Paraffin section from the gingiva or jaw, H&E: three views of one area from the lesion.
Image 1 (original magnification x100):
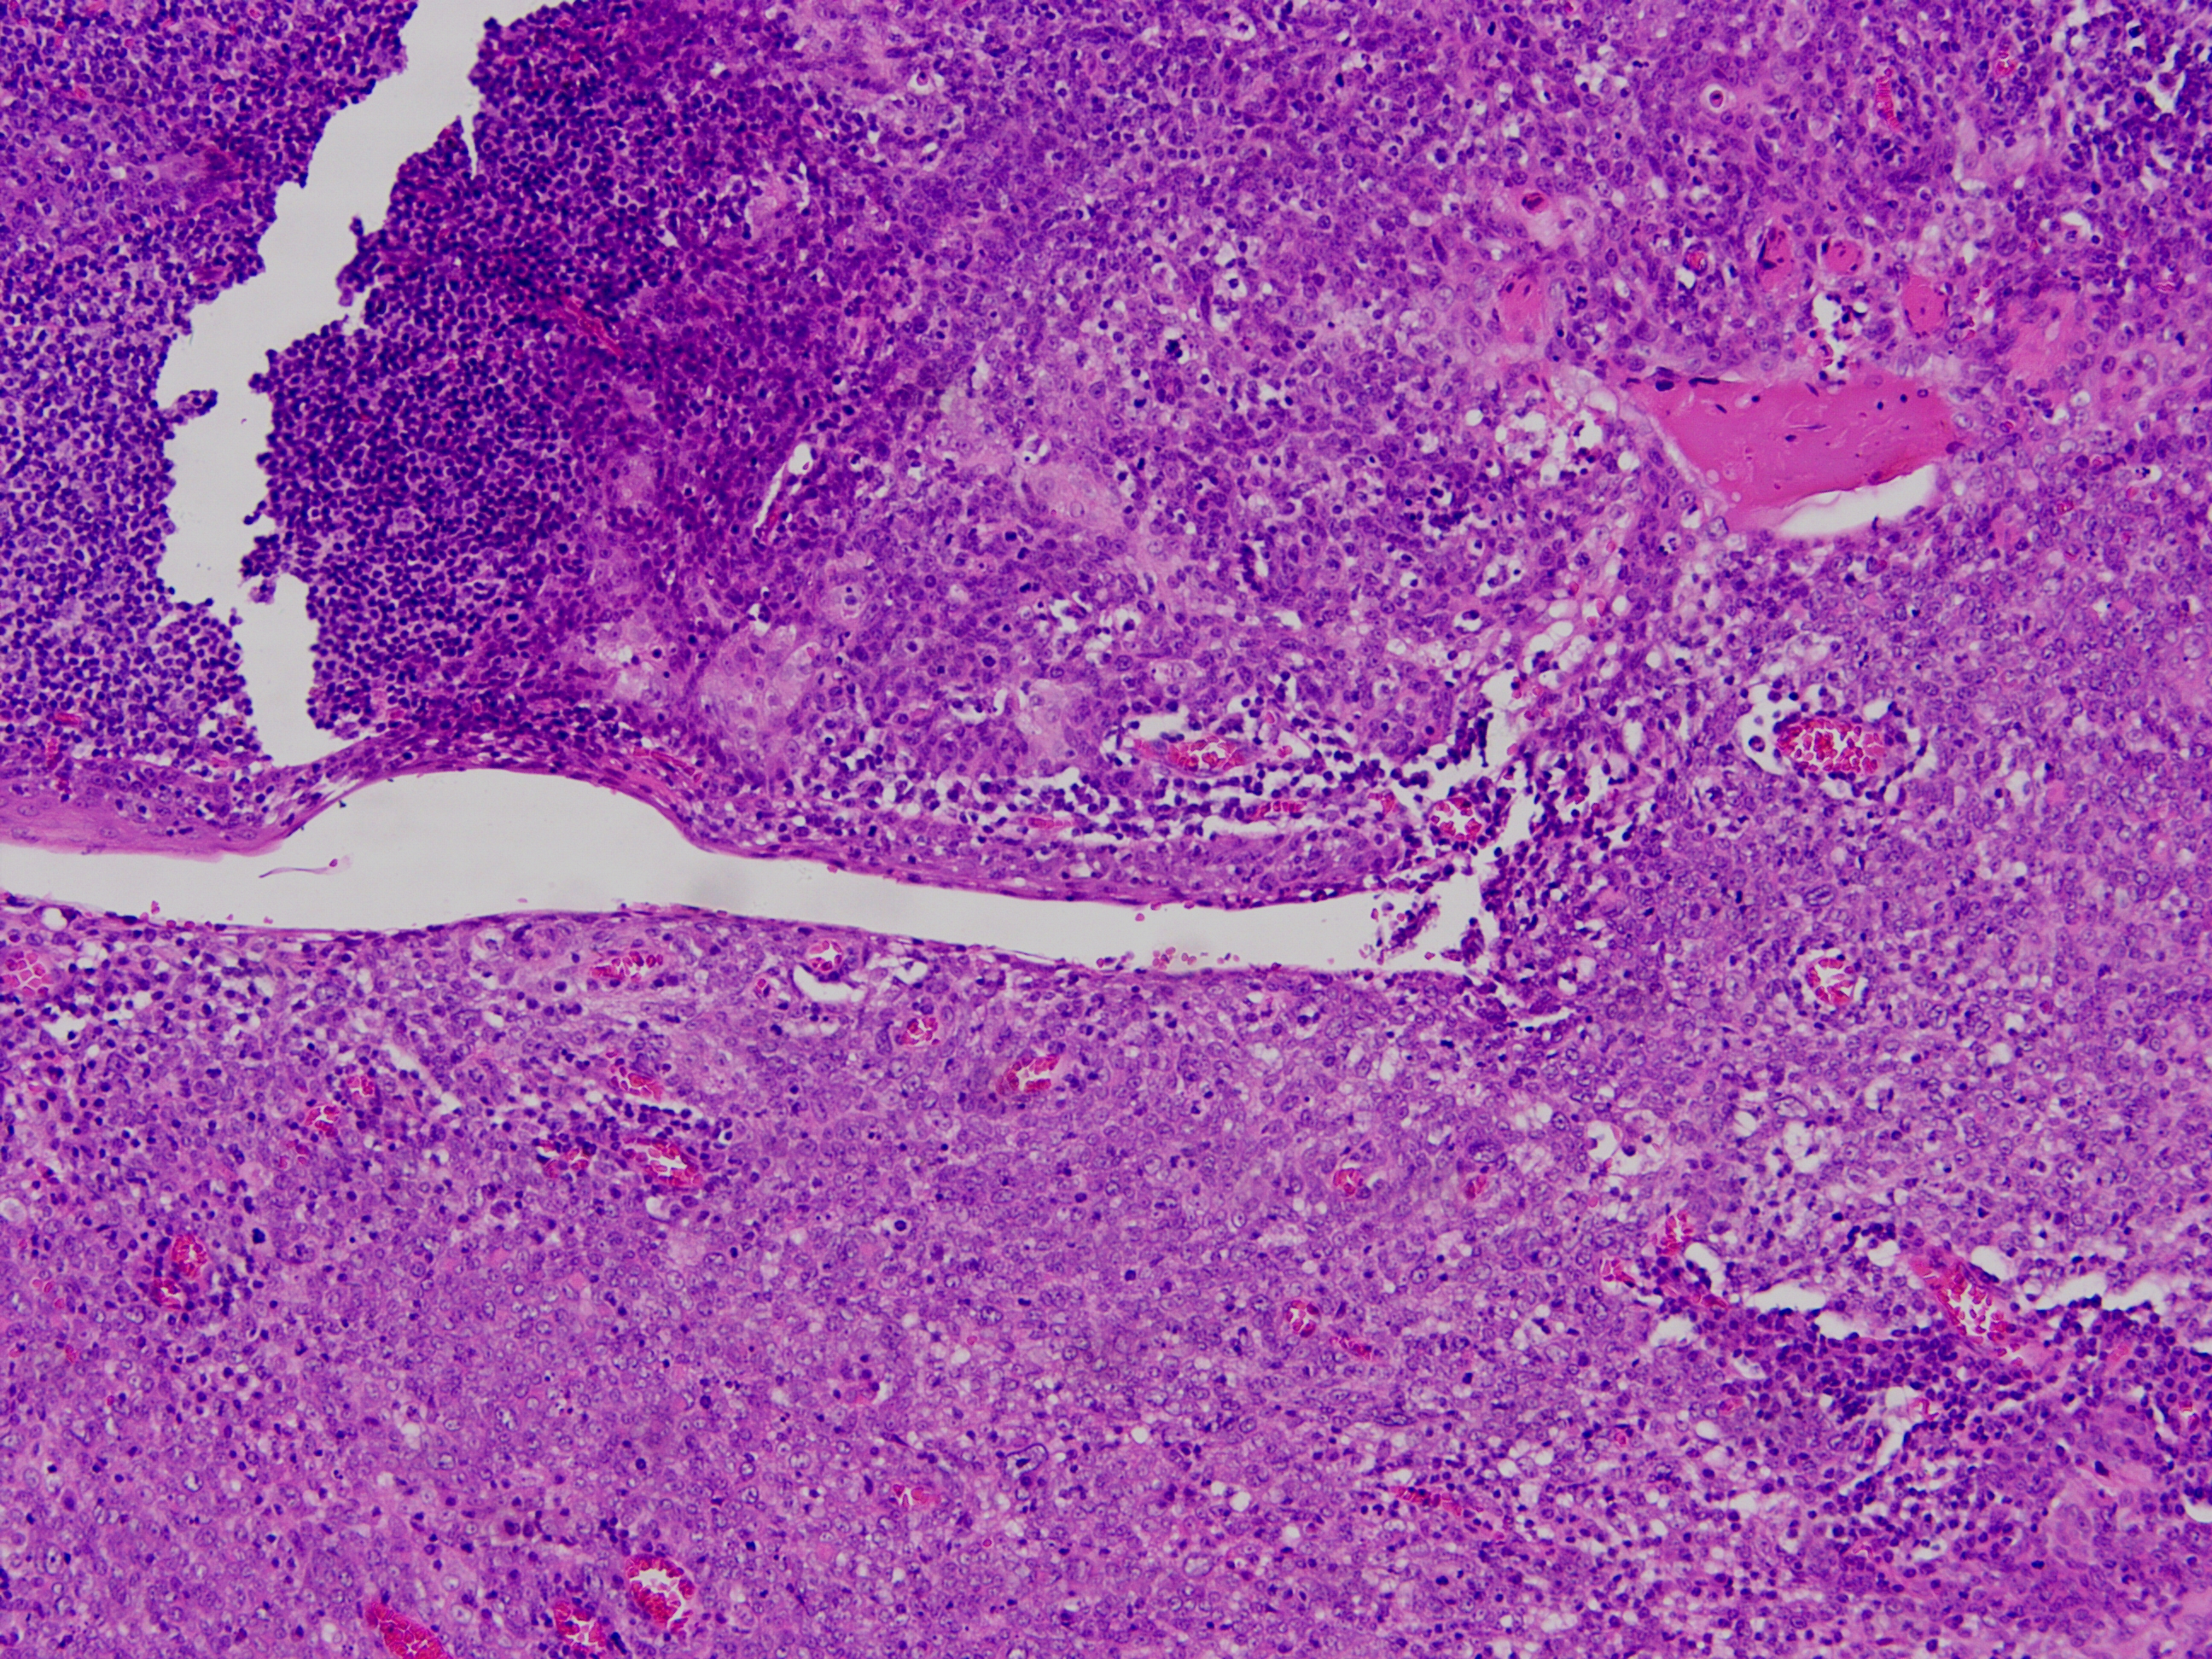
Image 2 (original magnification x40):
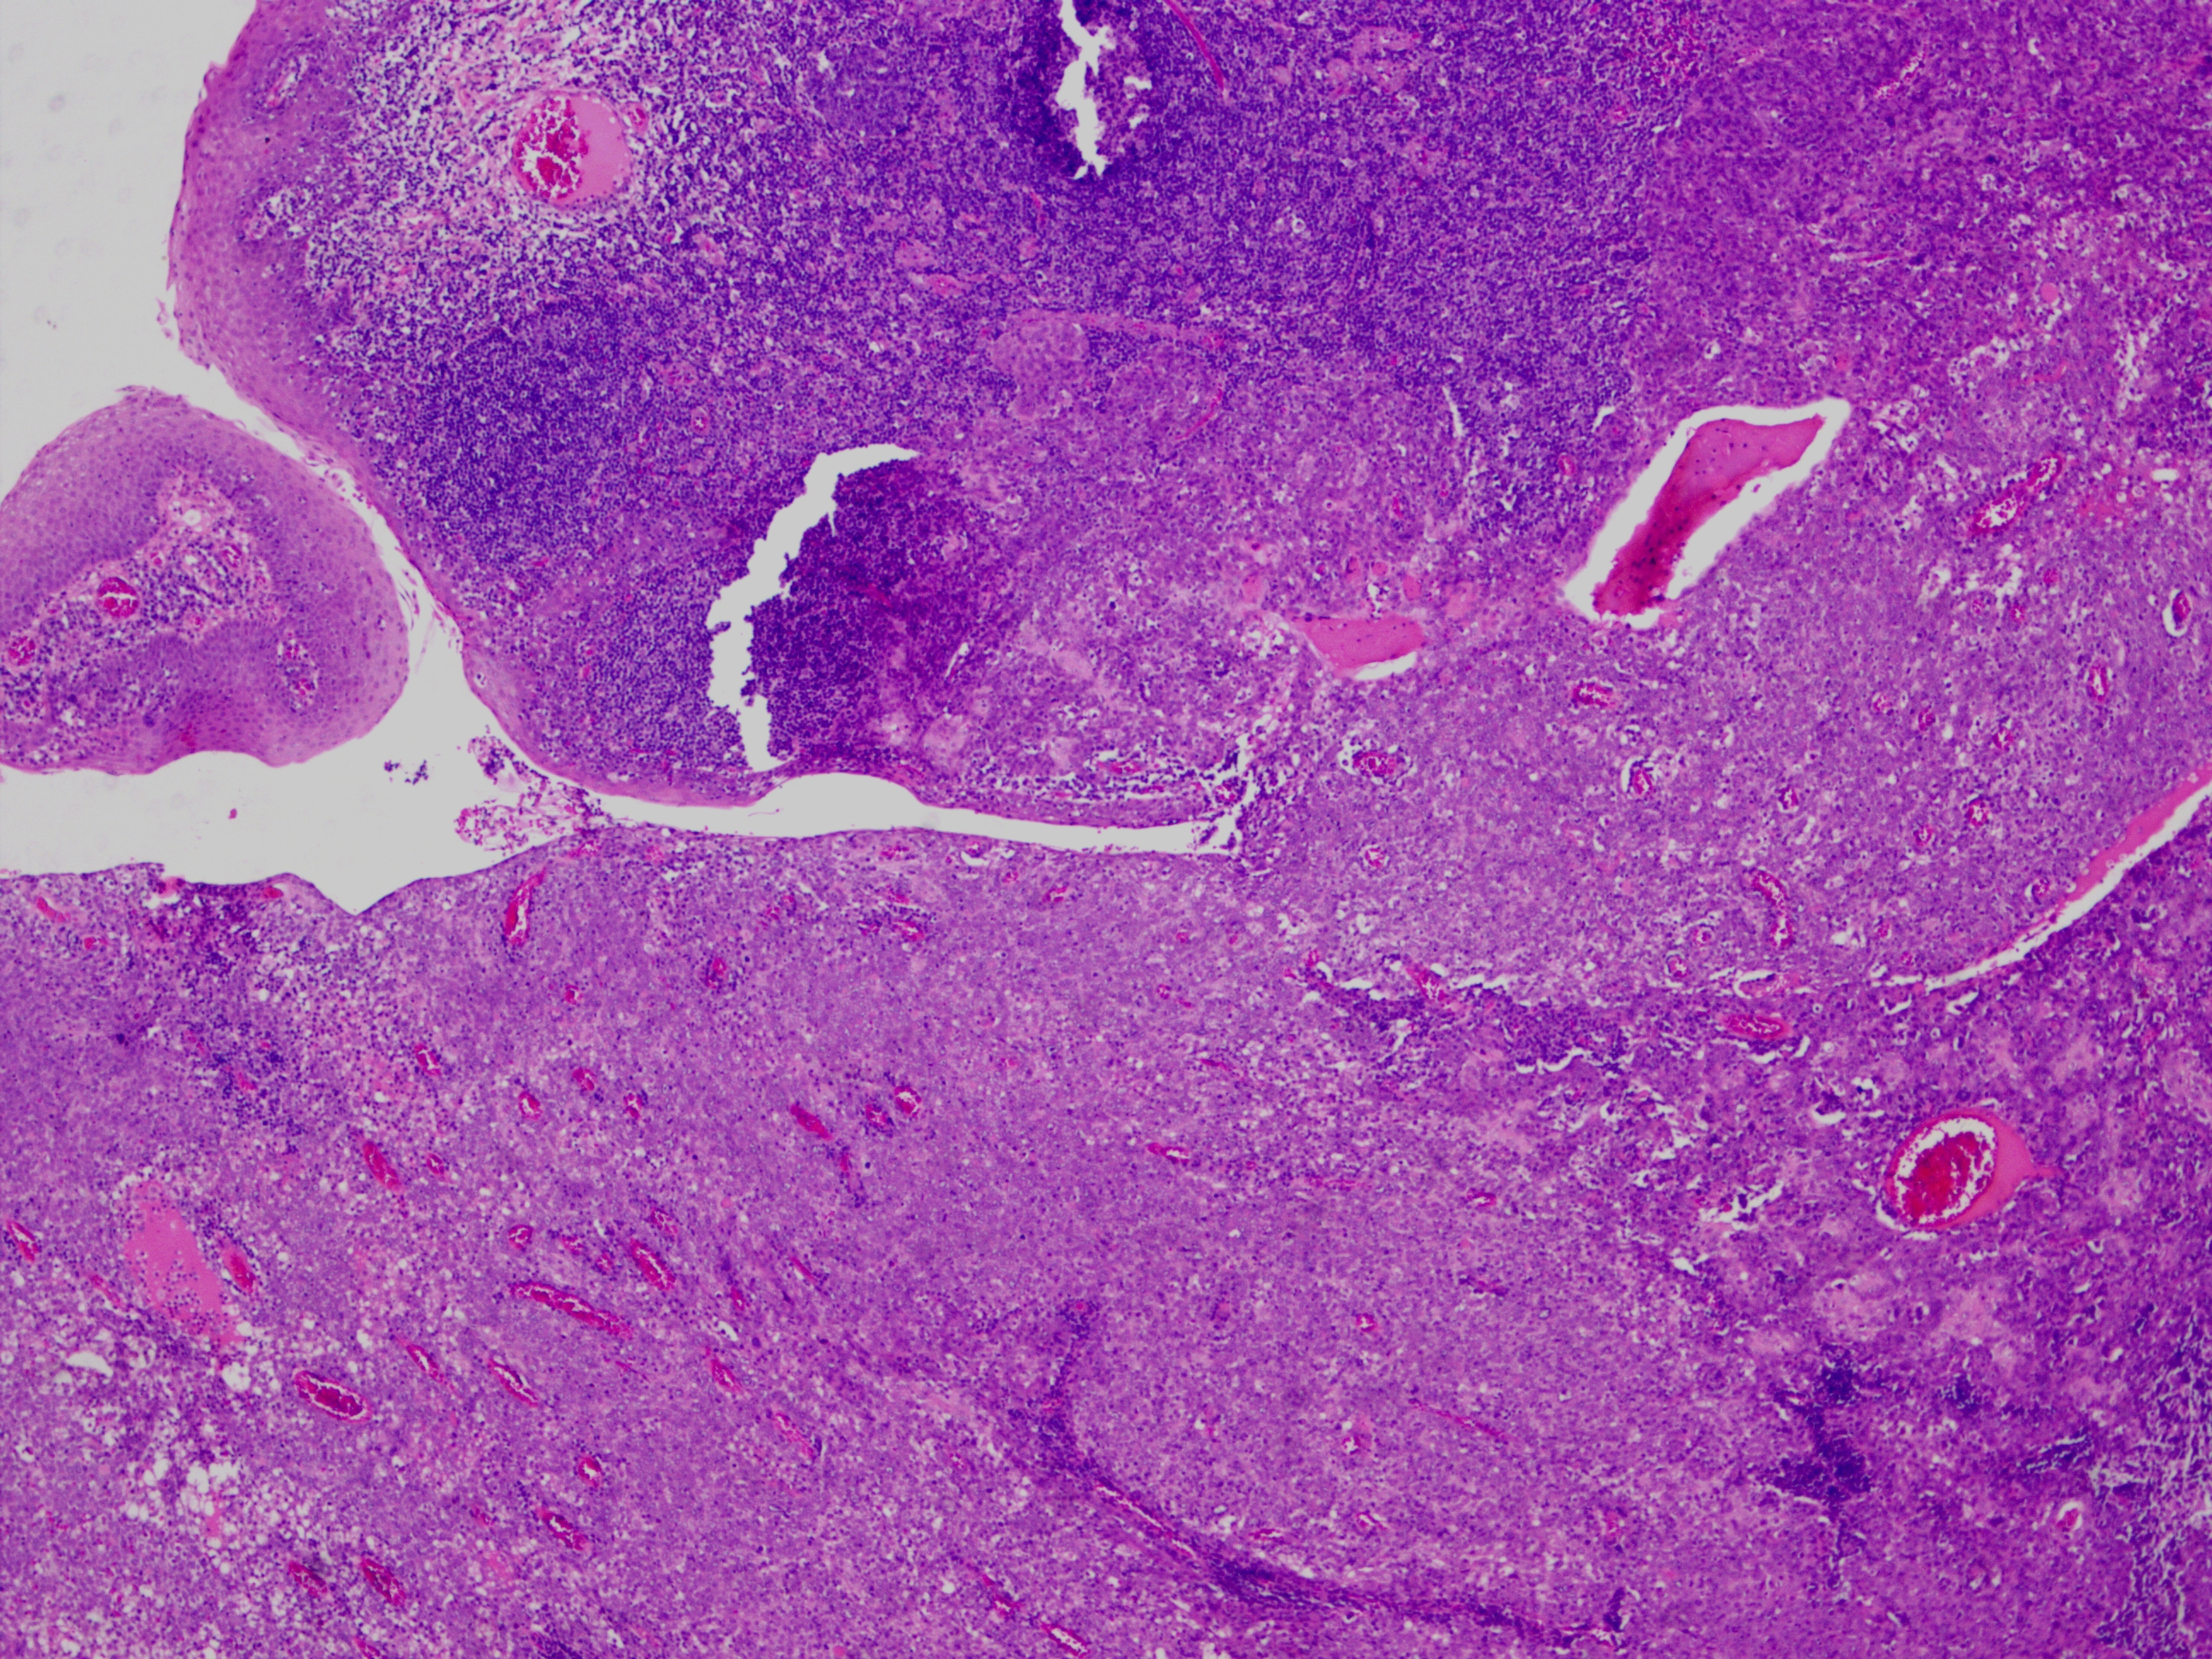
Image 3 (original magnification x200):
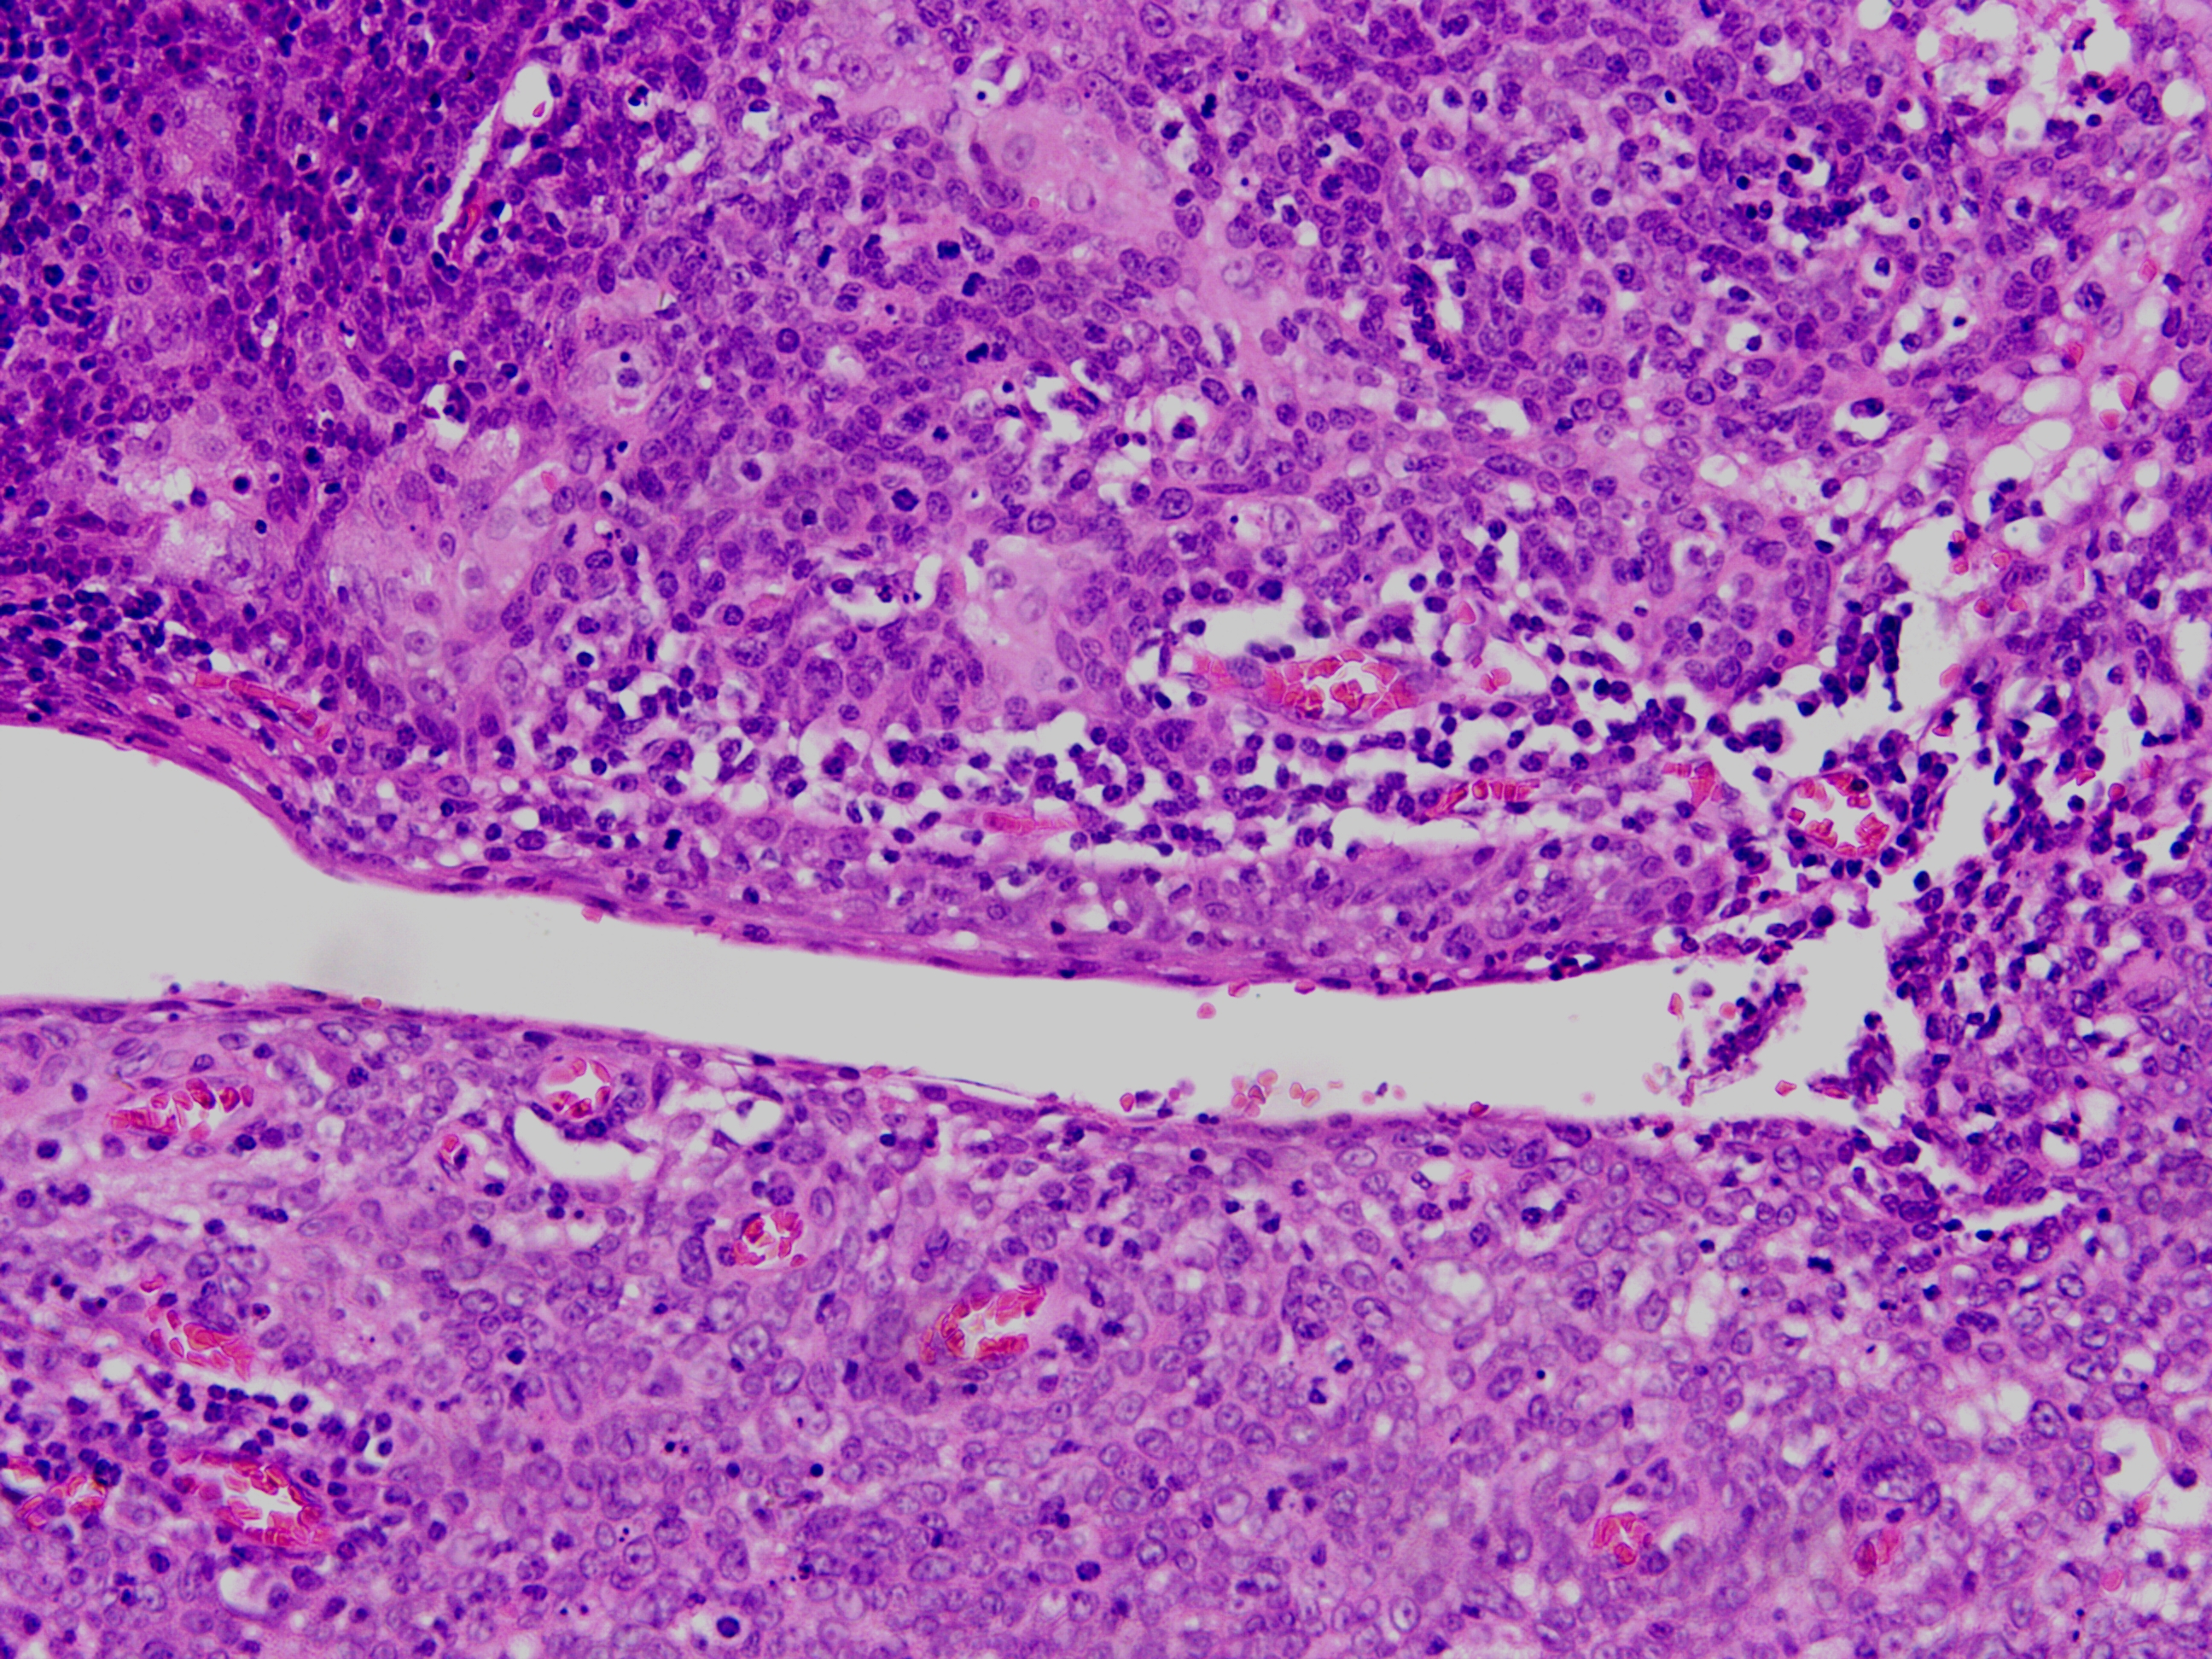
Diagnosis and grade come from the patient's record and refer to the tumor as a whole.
The recorded diagnosis is squamous cell carcinoma, poorly differentiated.